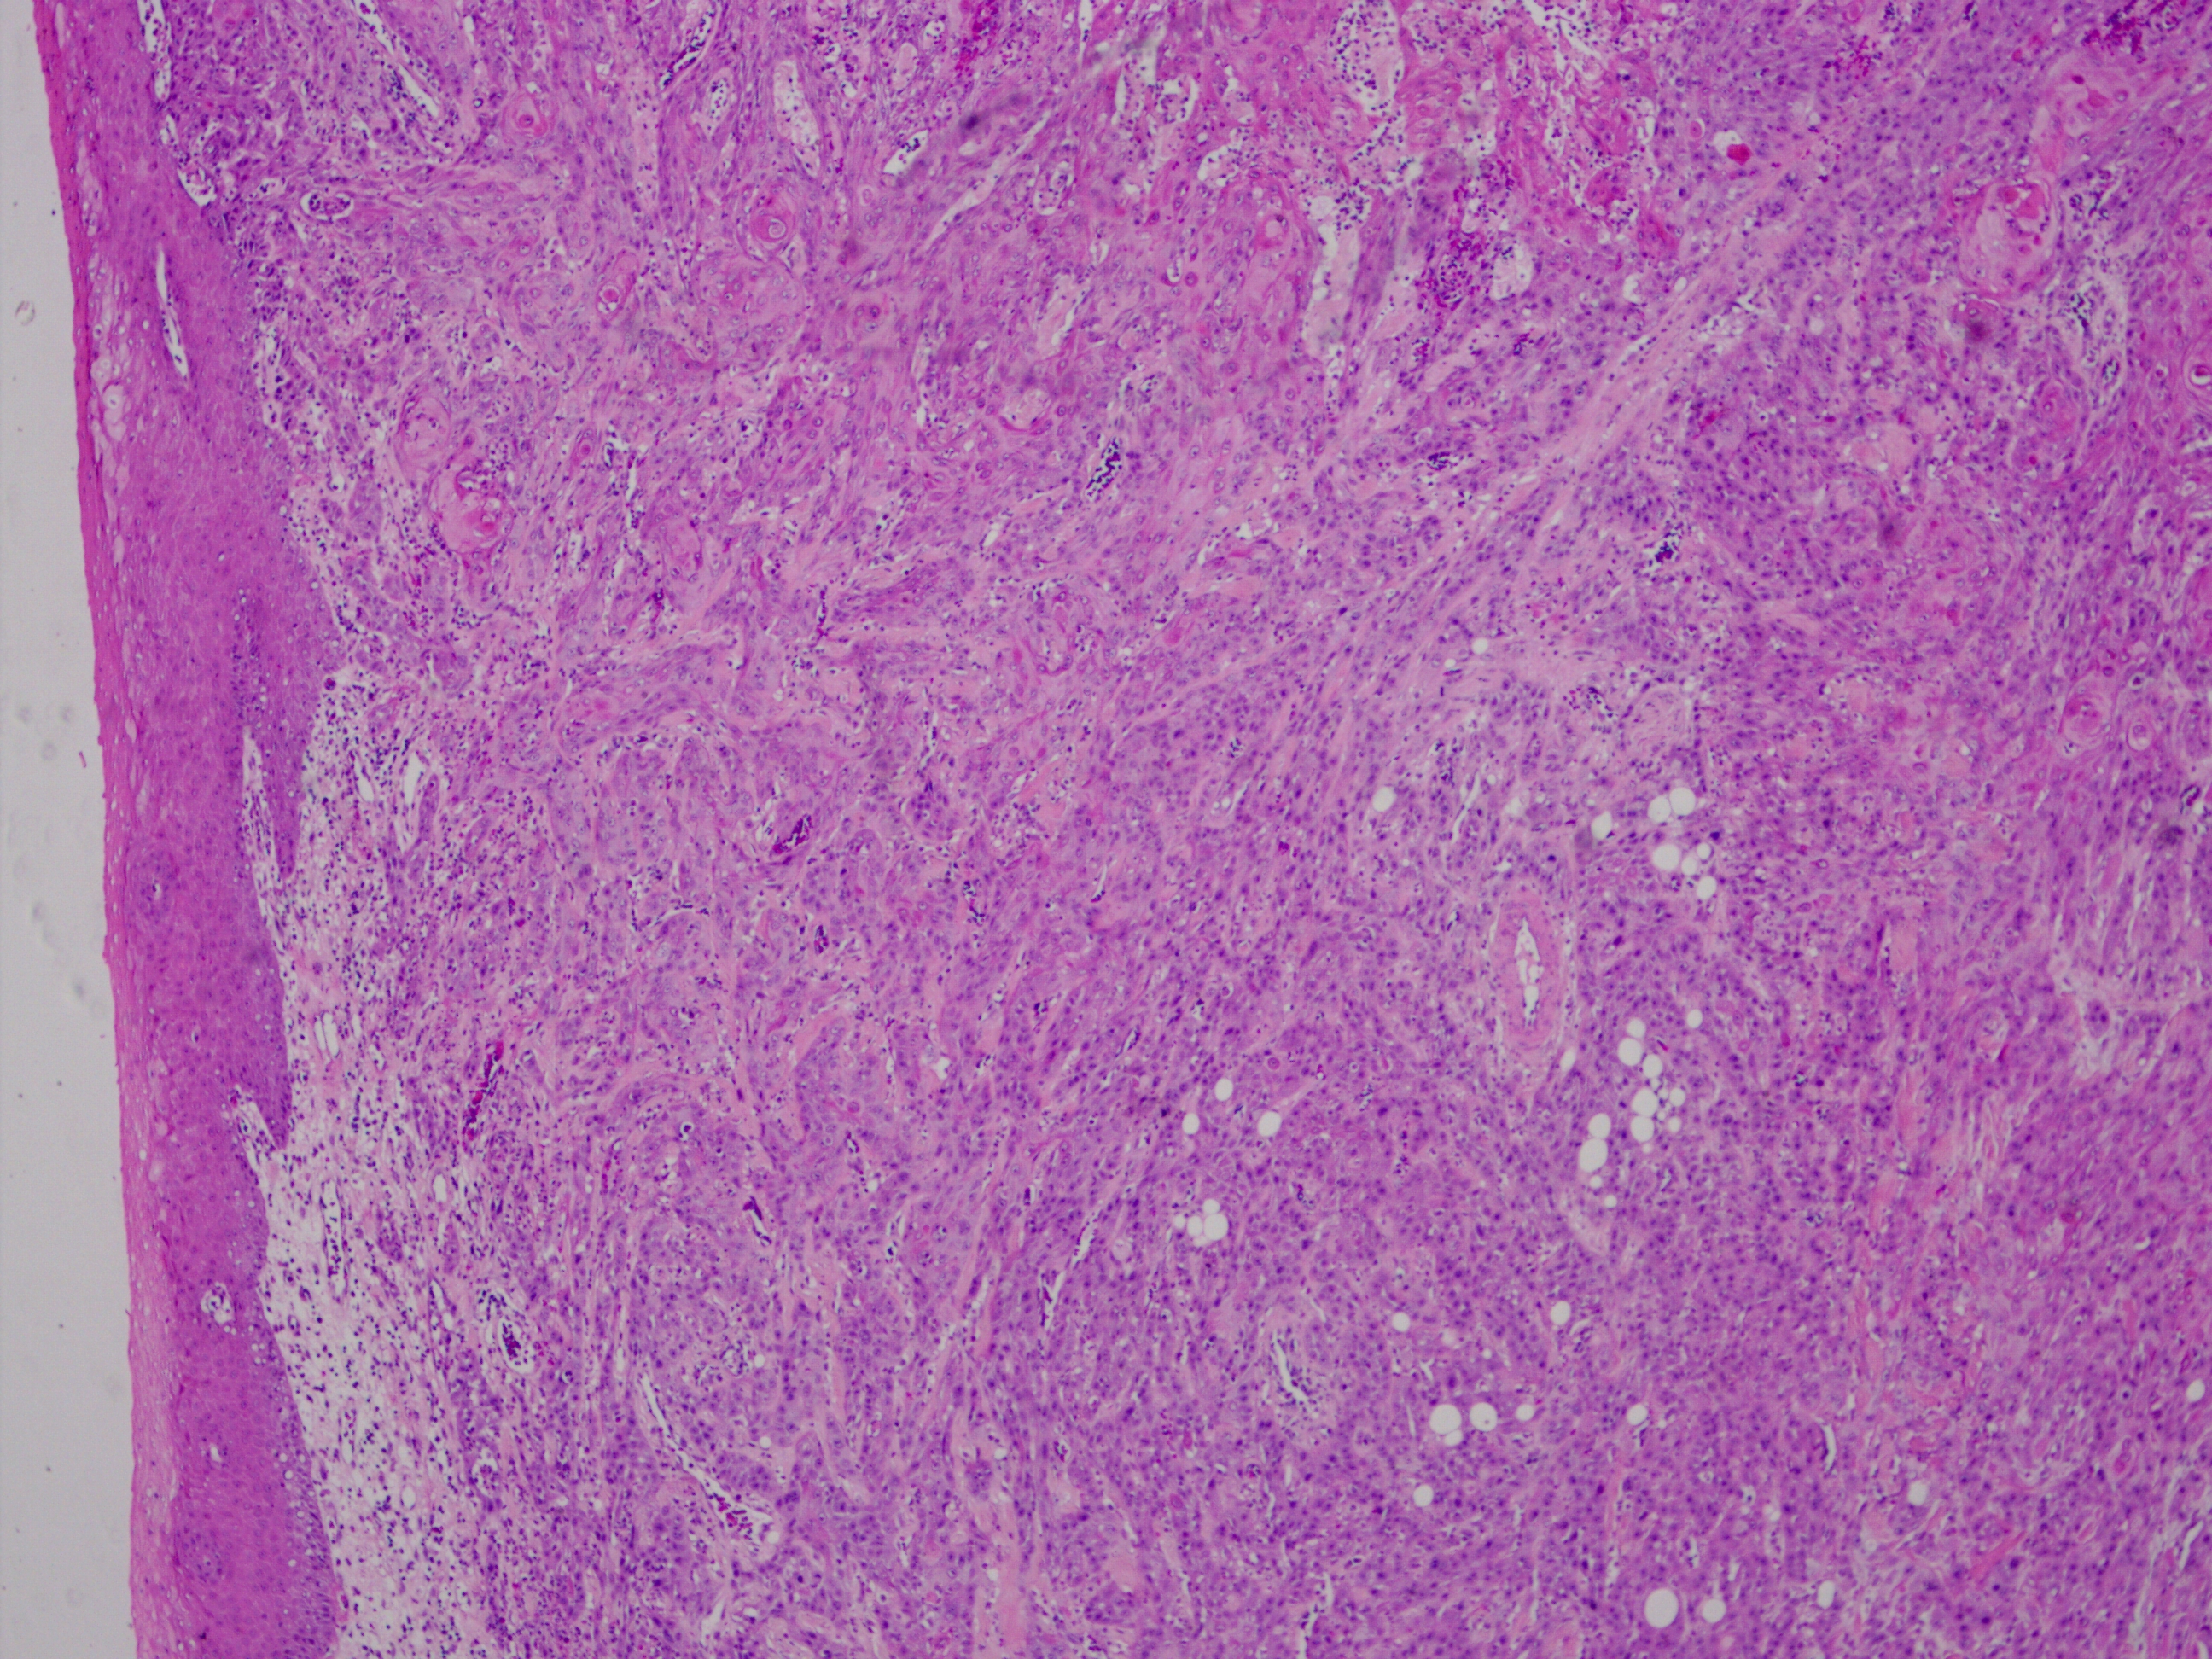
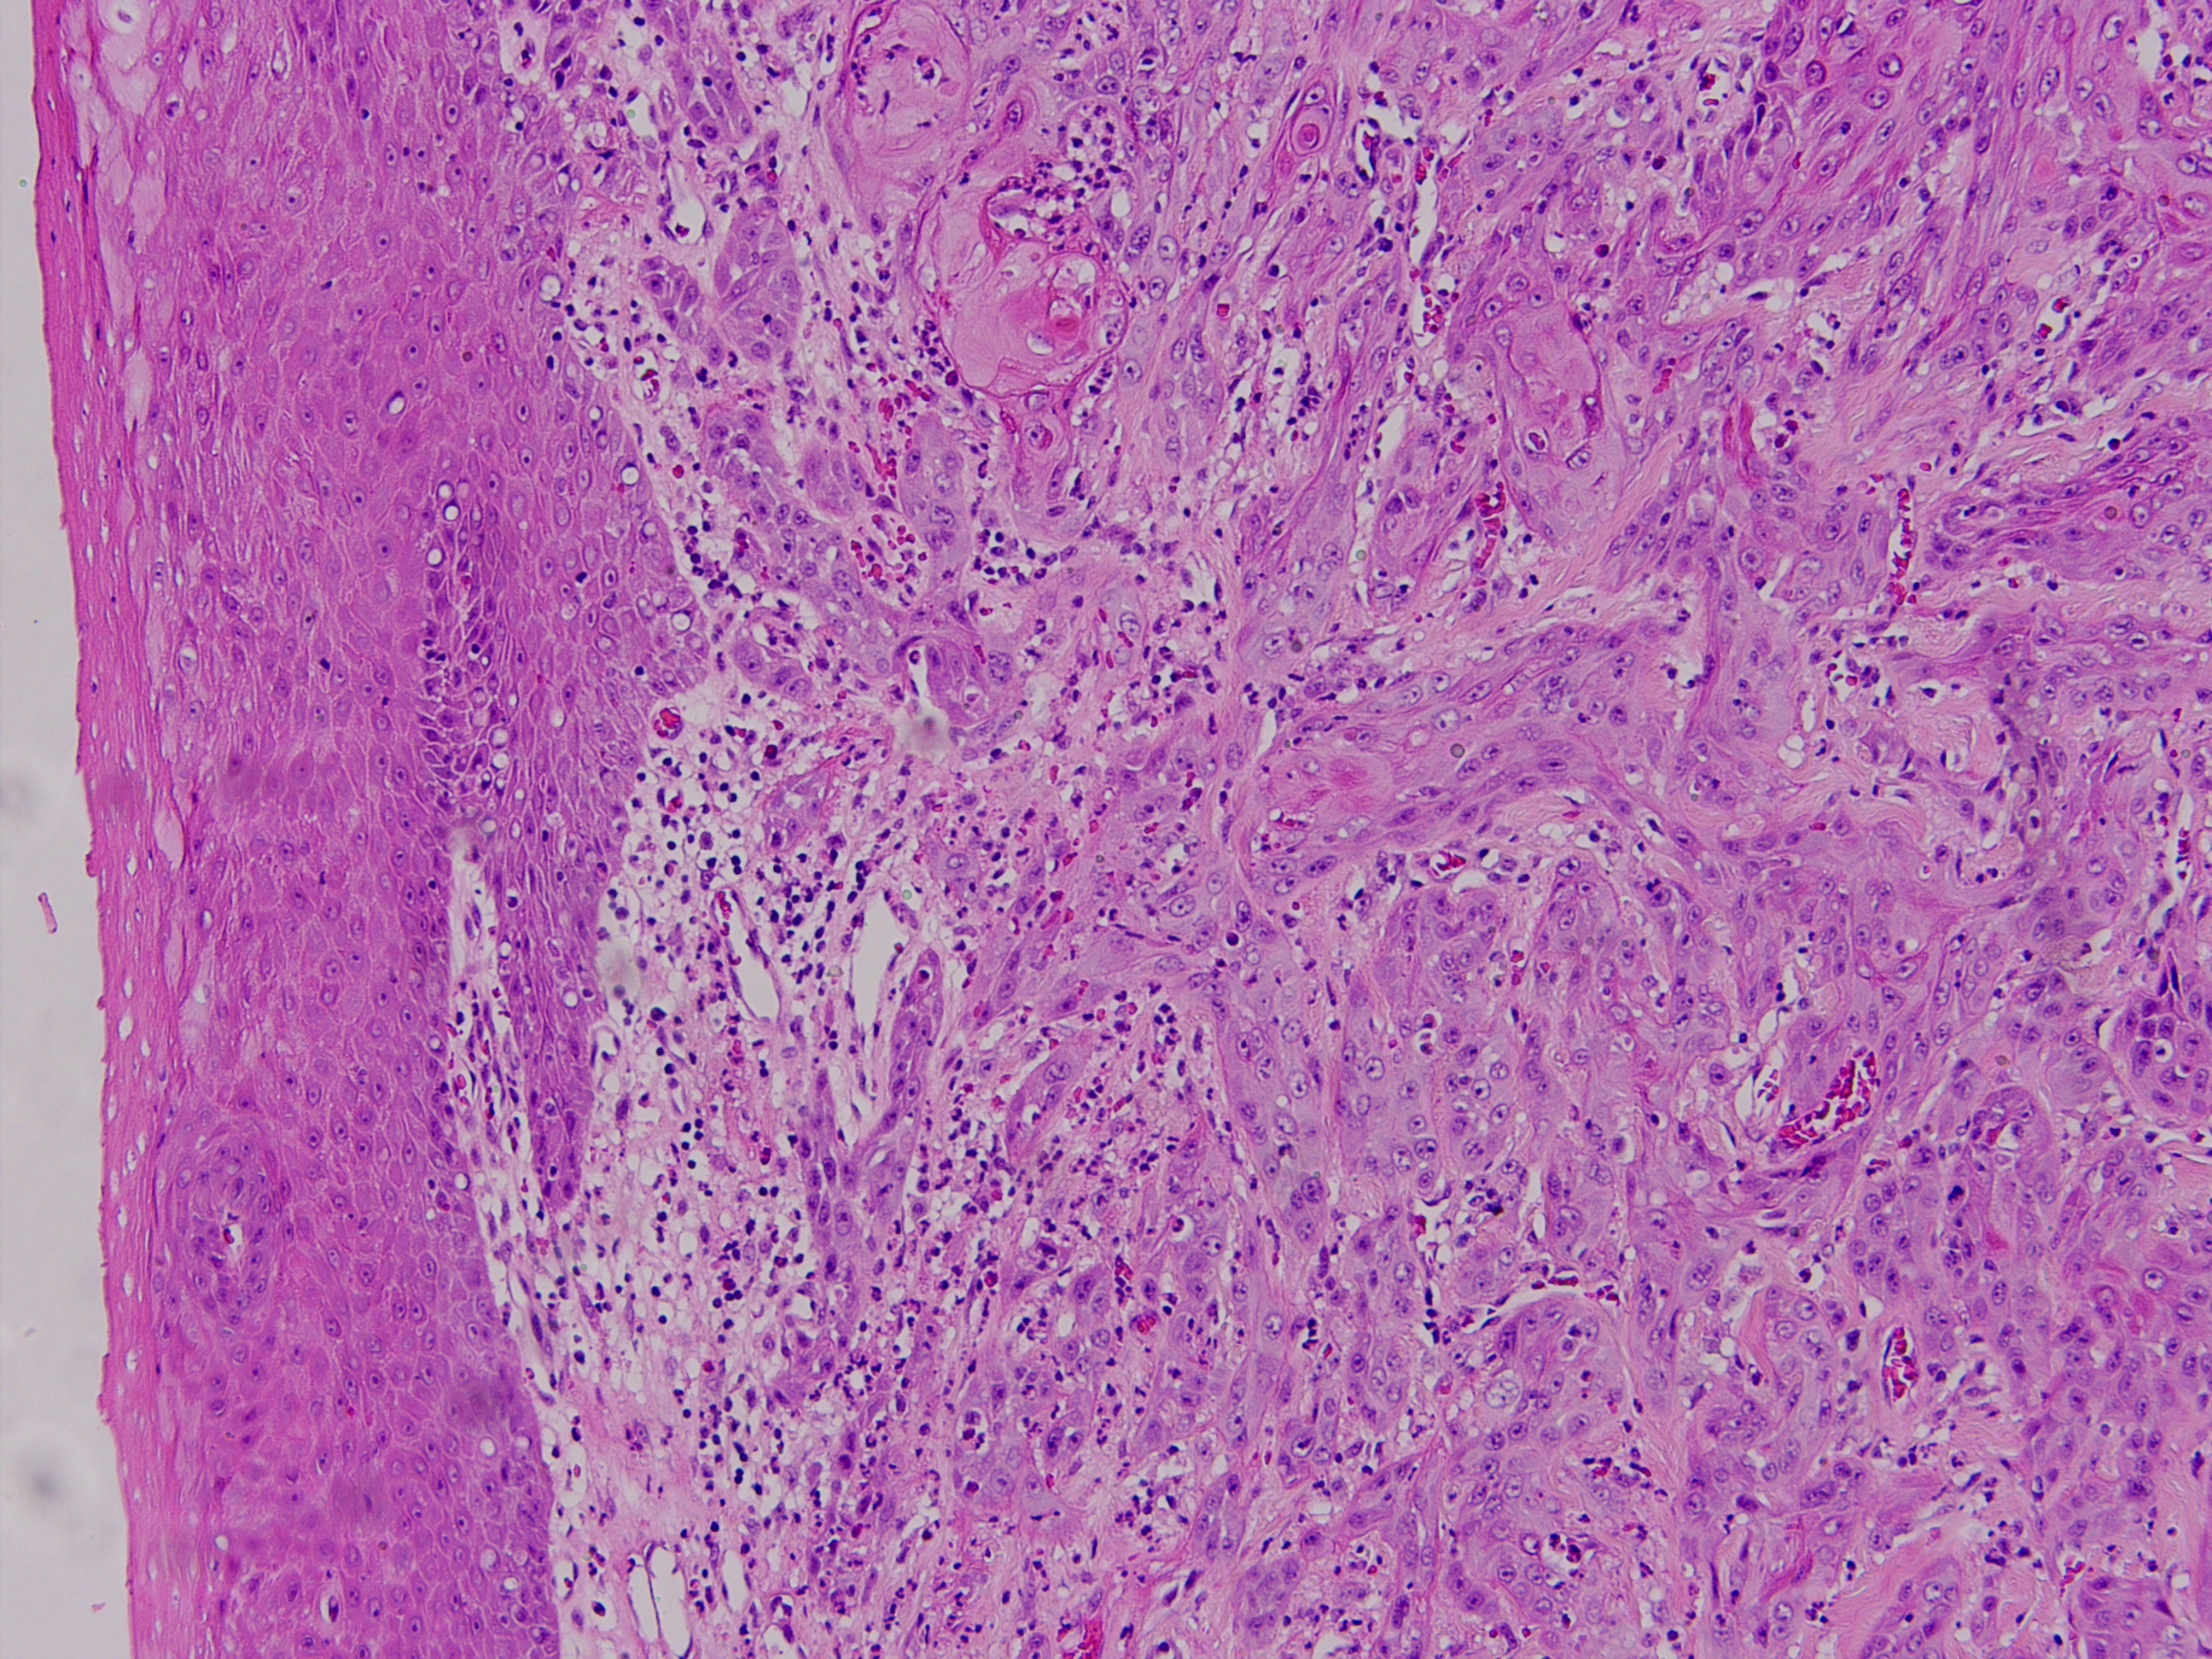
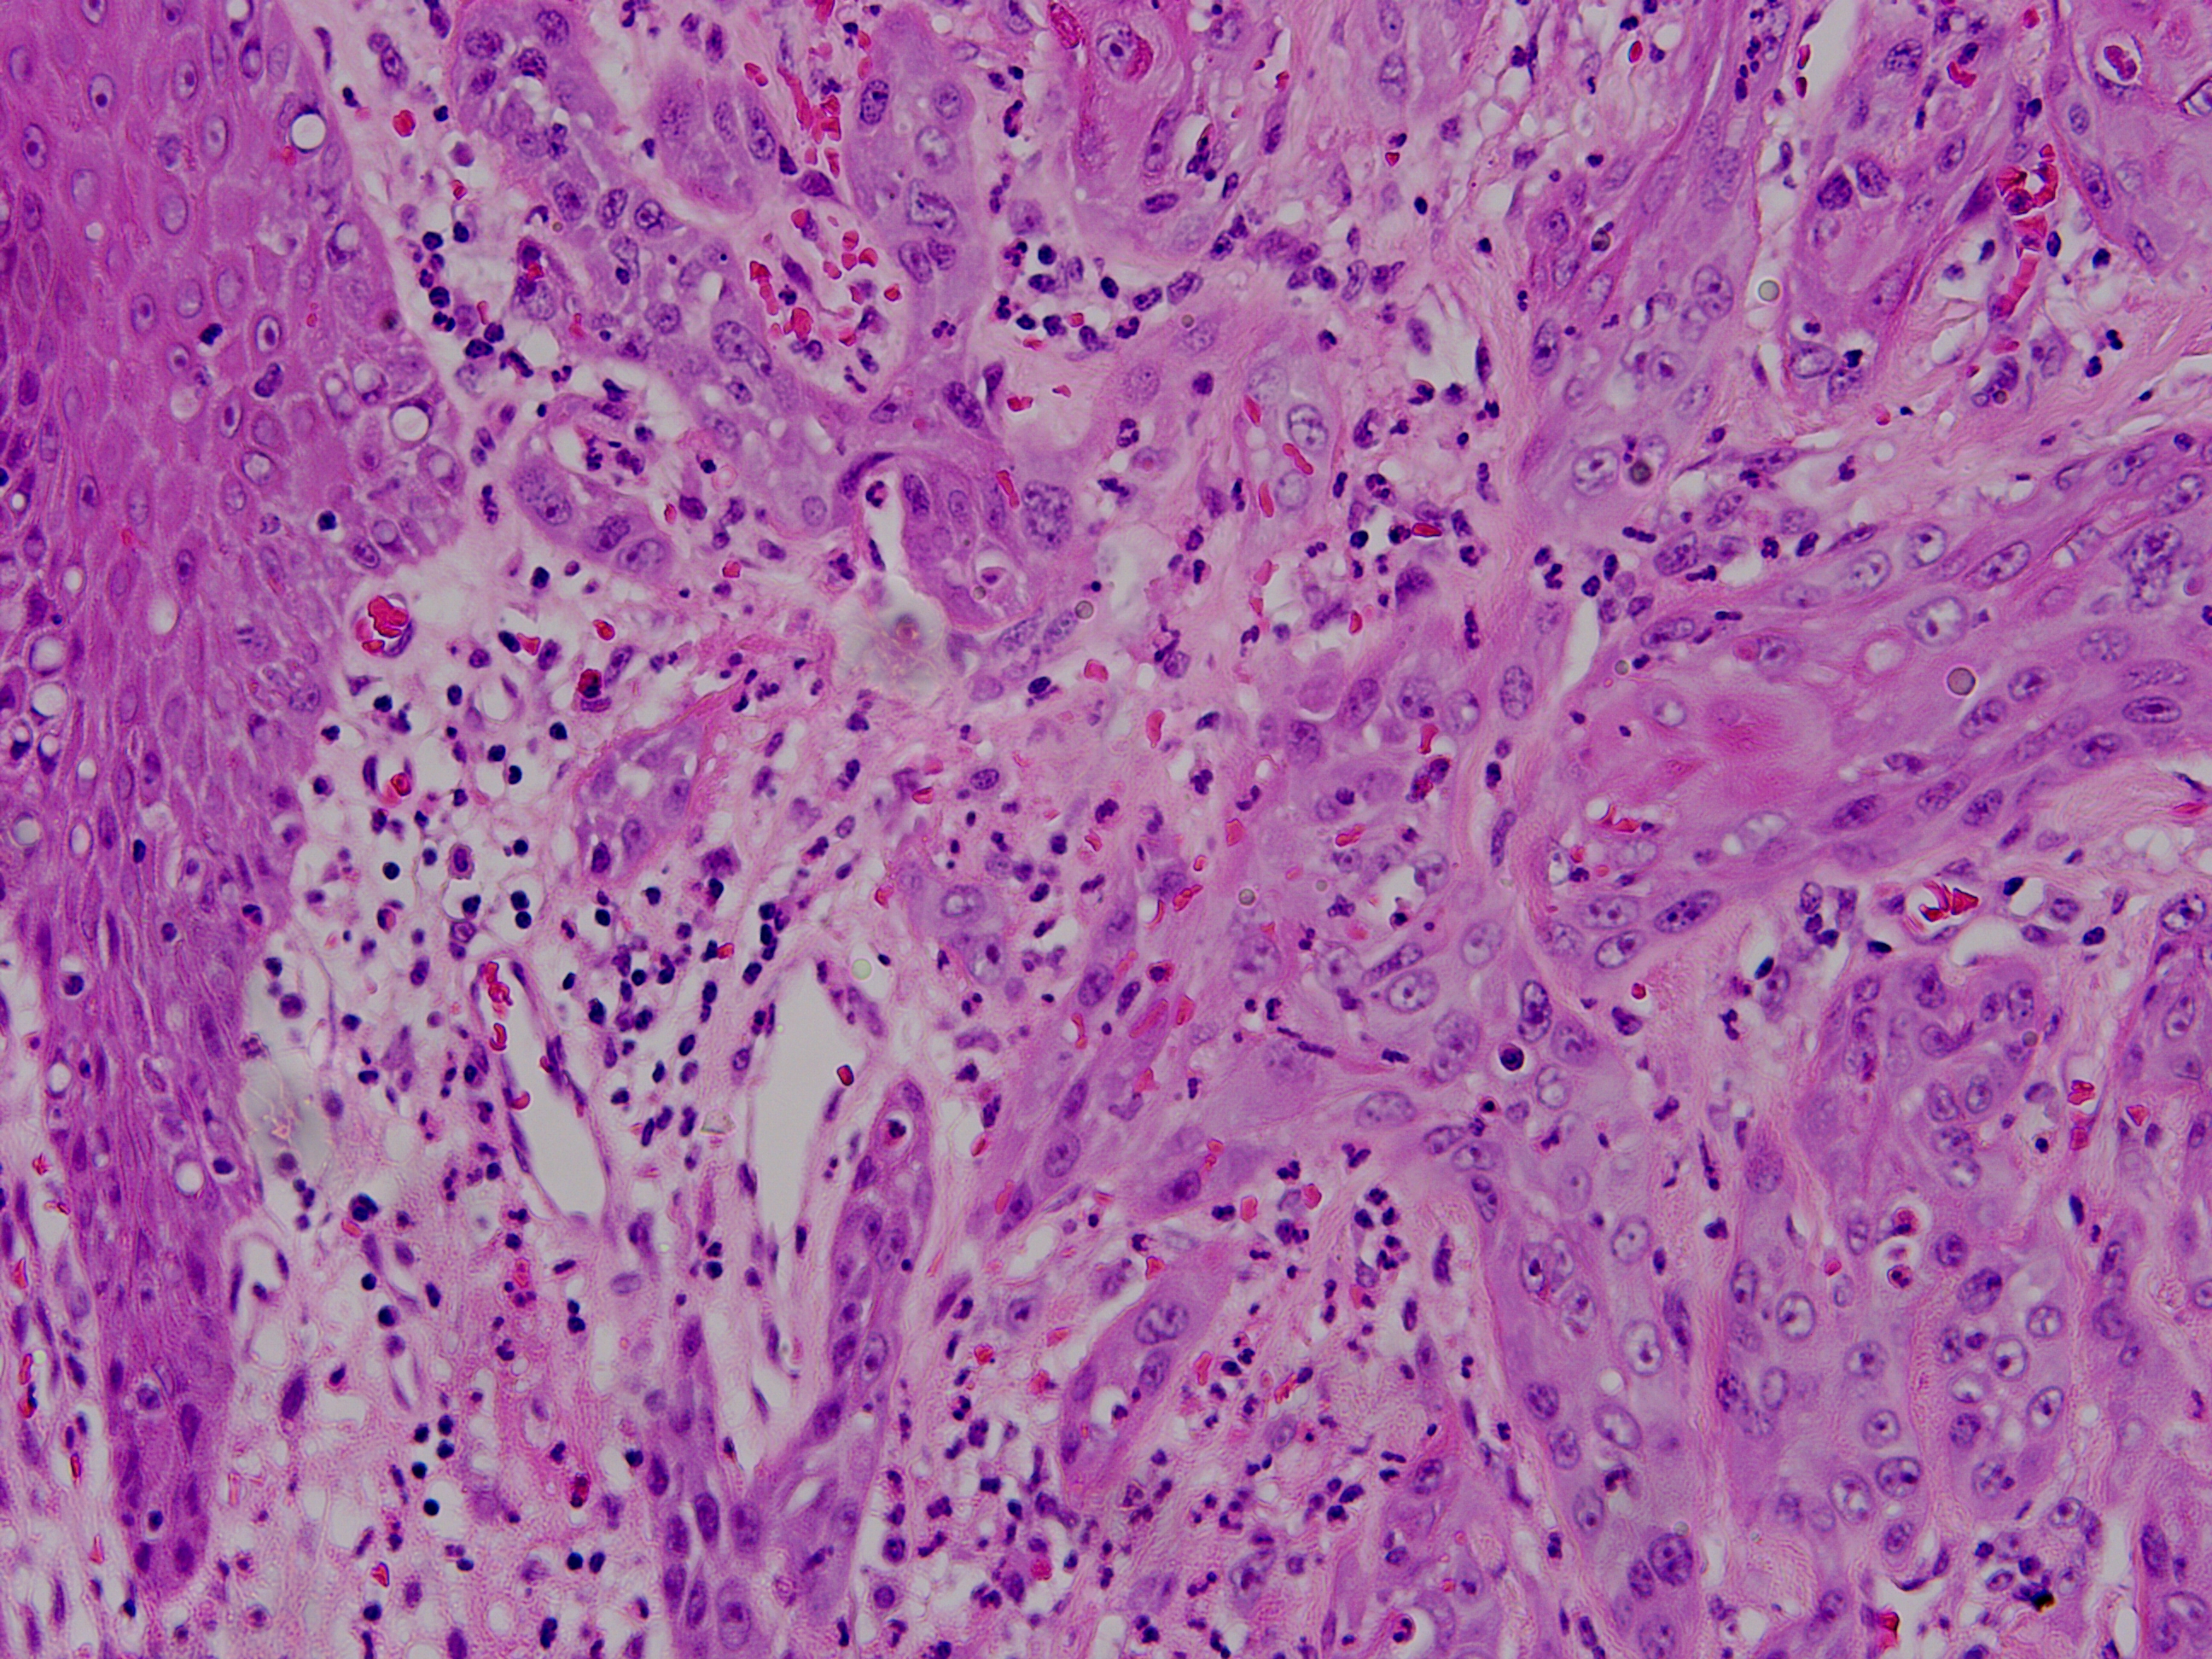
Hematoxylin and eosin section from the gingiva or jaw, with the tumor photographed through the microscope at original magnifications of x40, x100 and x200, in that order.
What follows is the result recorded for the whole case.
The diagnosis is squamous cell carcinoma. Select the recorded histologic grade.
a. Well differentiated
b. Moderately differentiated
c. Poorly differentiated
Moderately differentiated (option b).